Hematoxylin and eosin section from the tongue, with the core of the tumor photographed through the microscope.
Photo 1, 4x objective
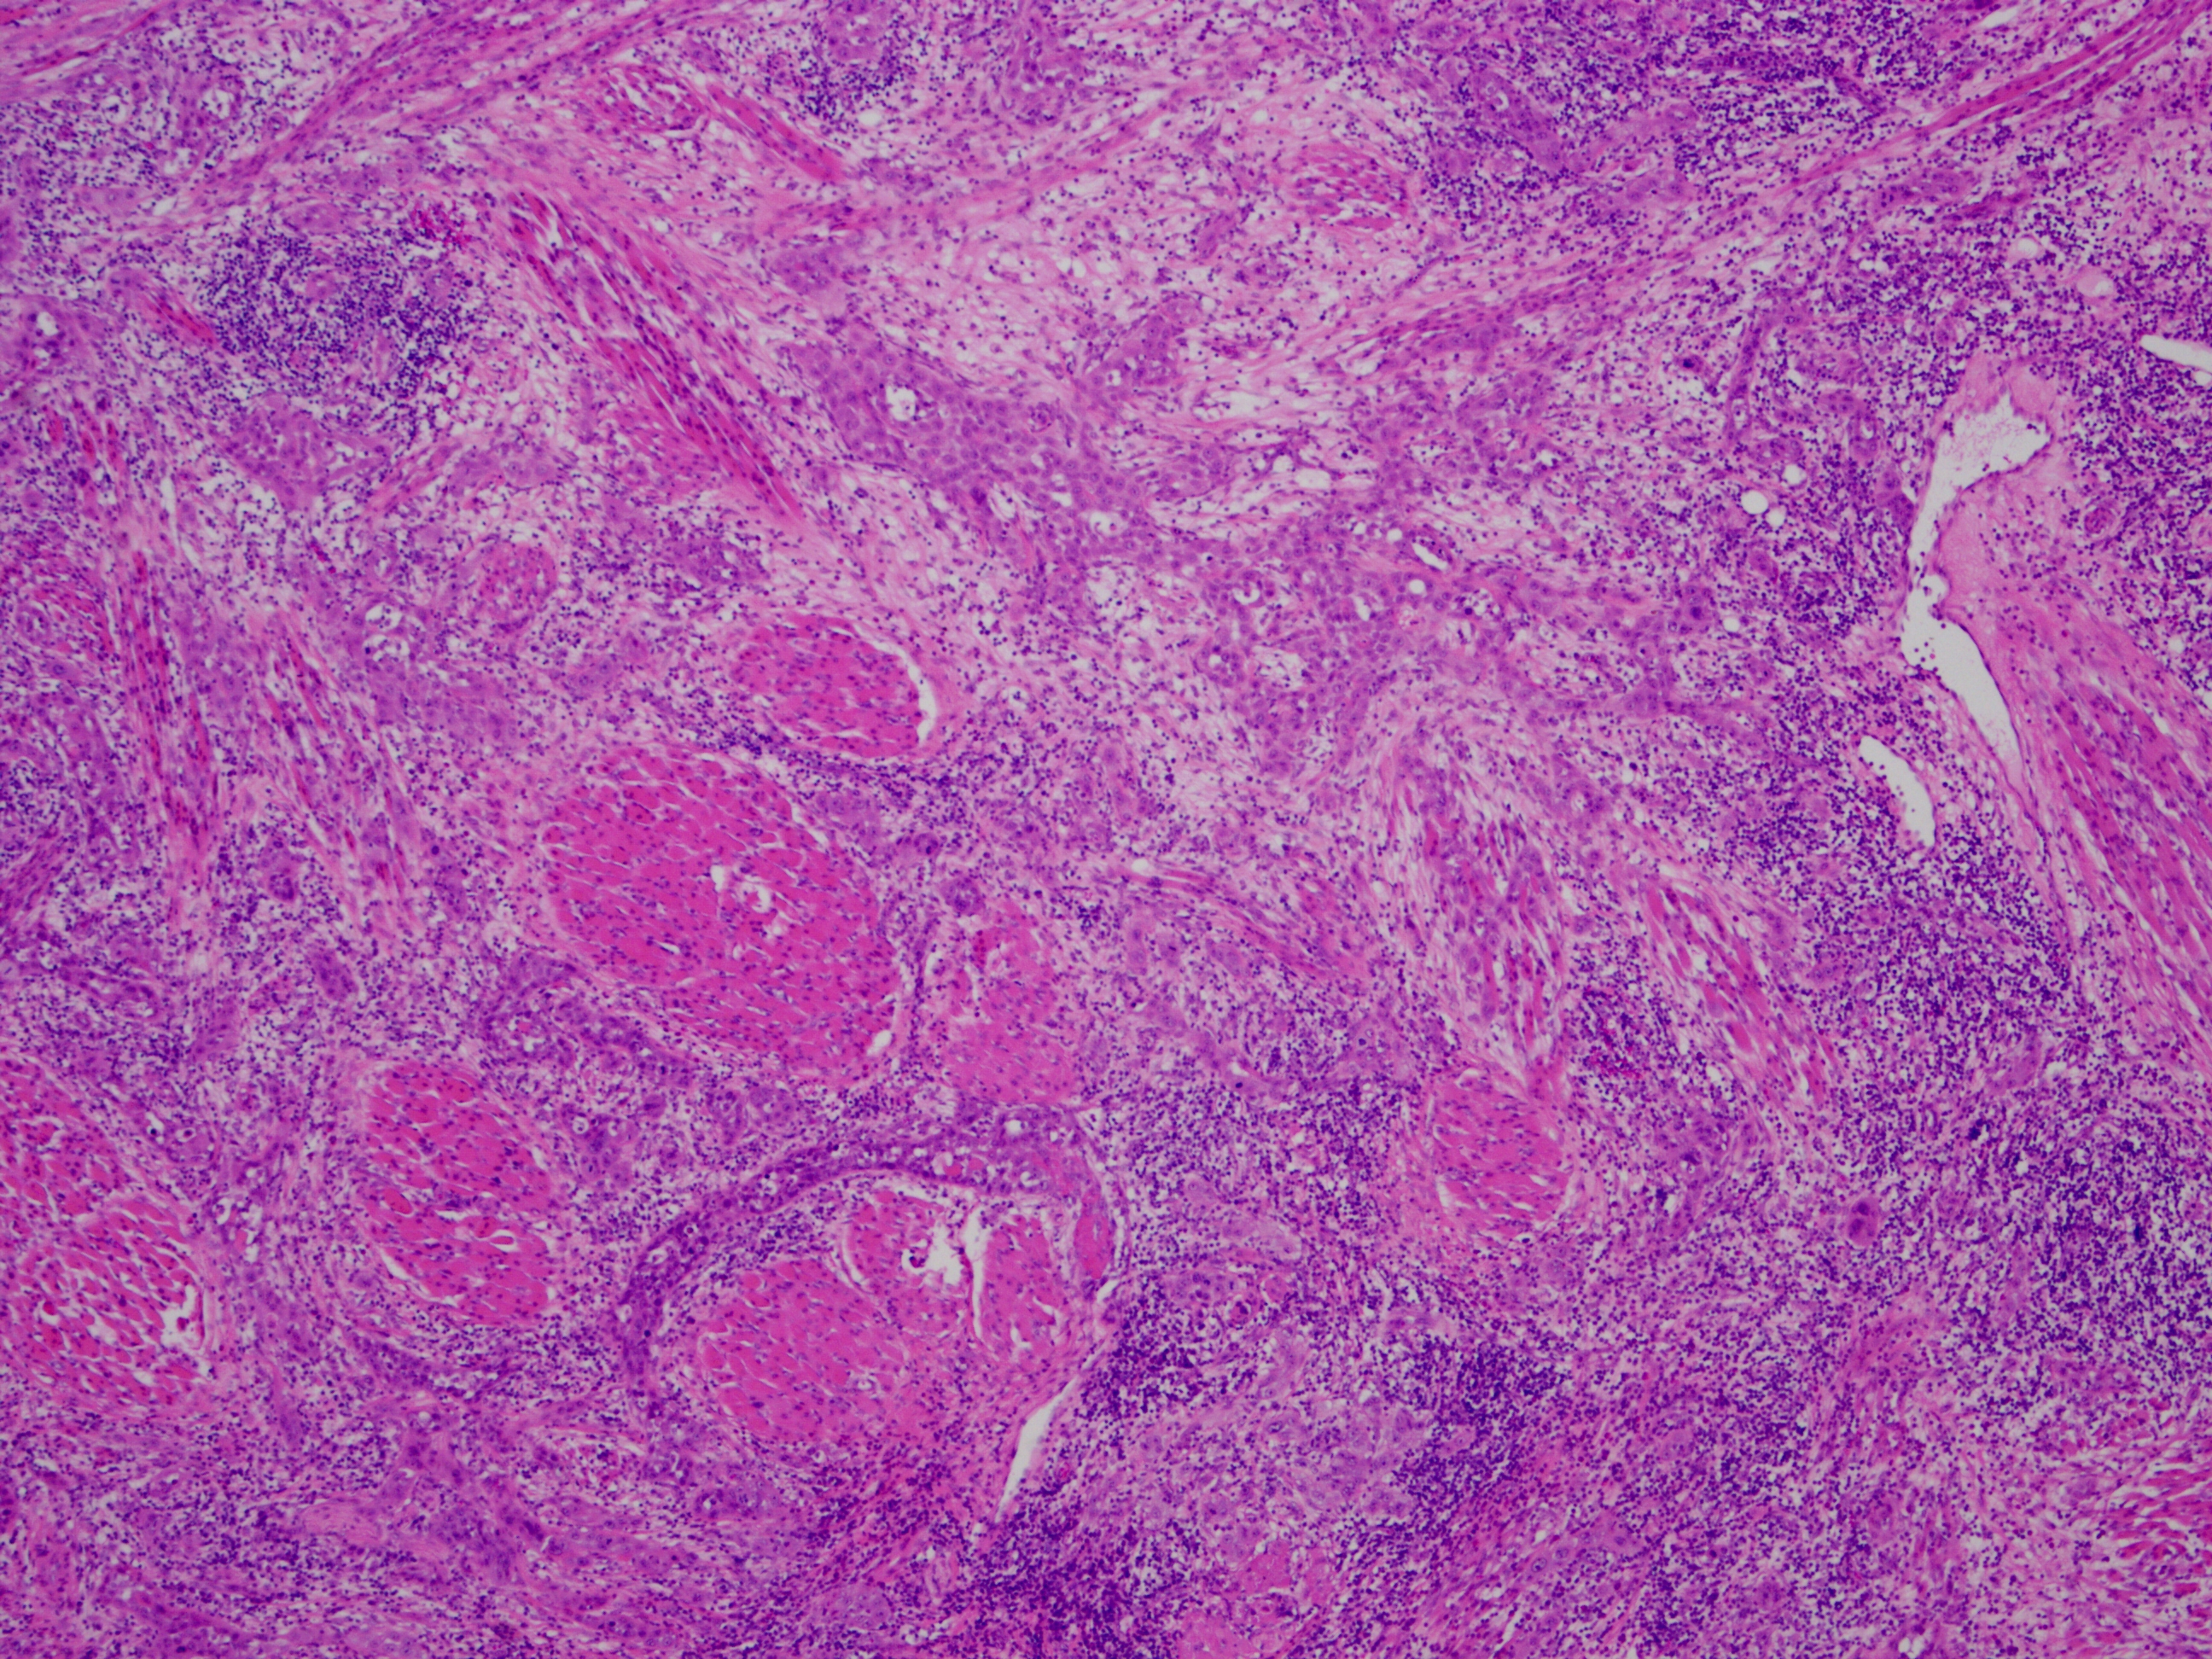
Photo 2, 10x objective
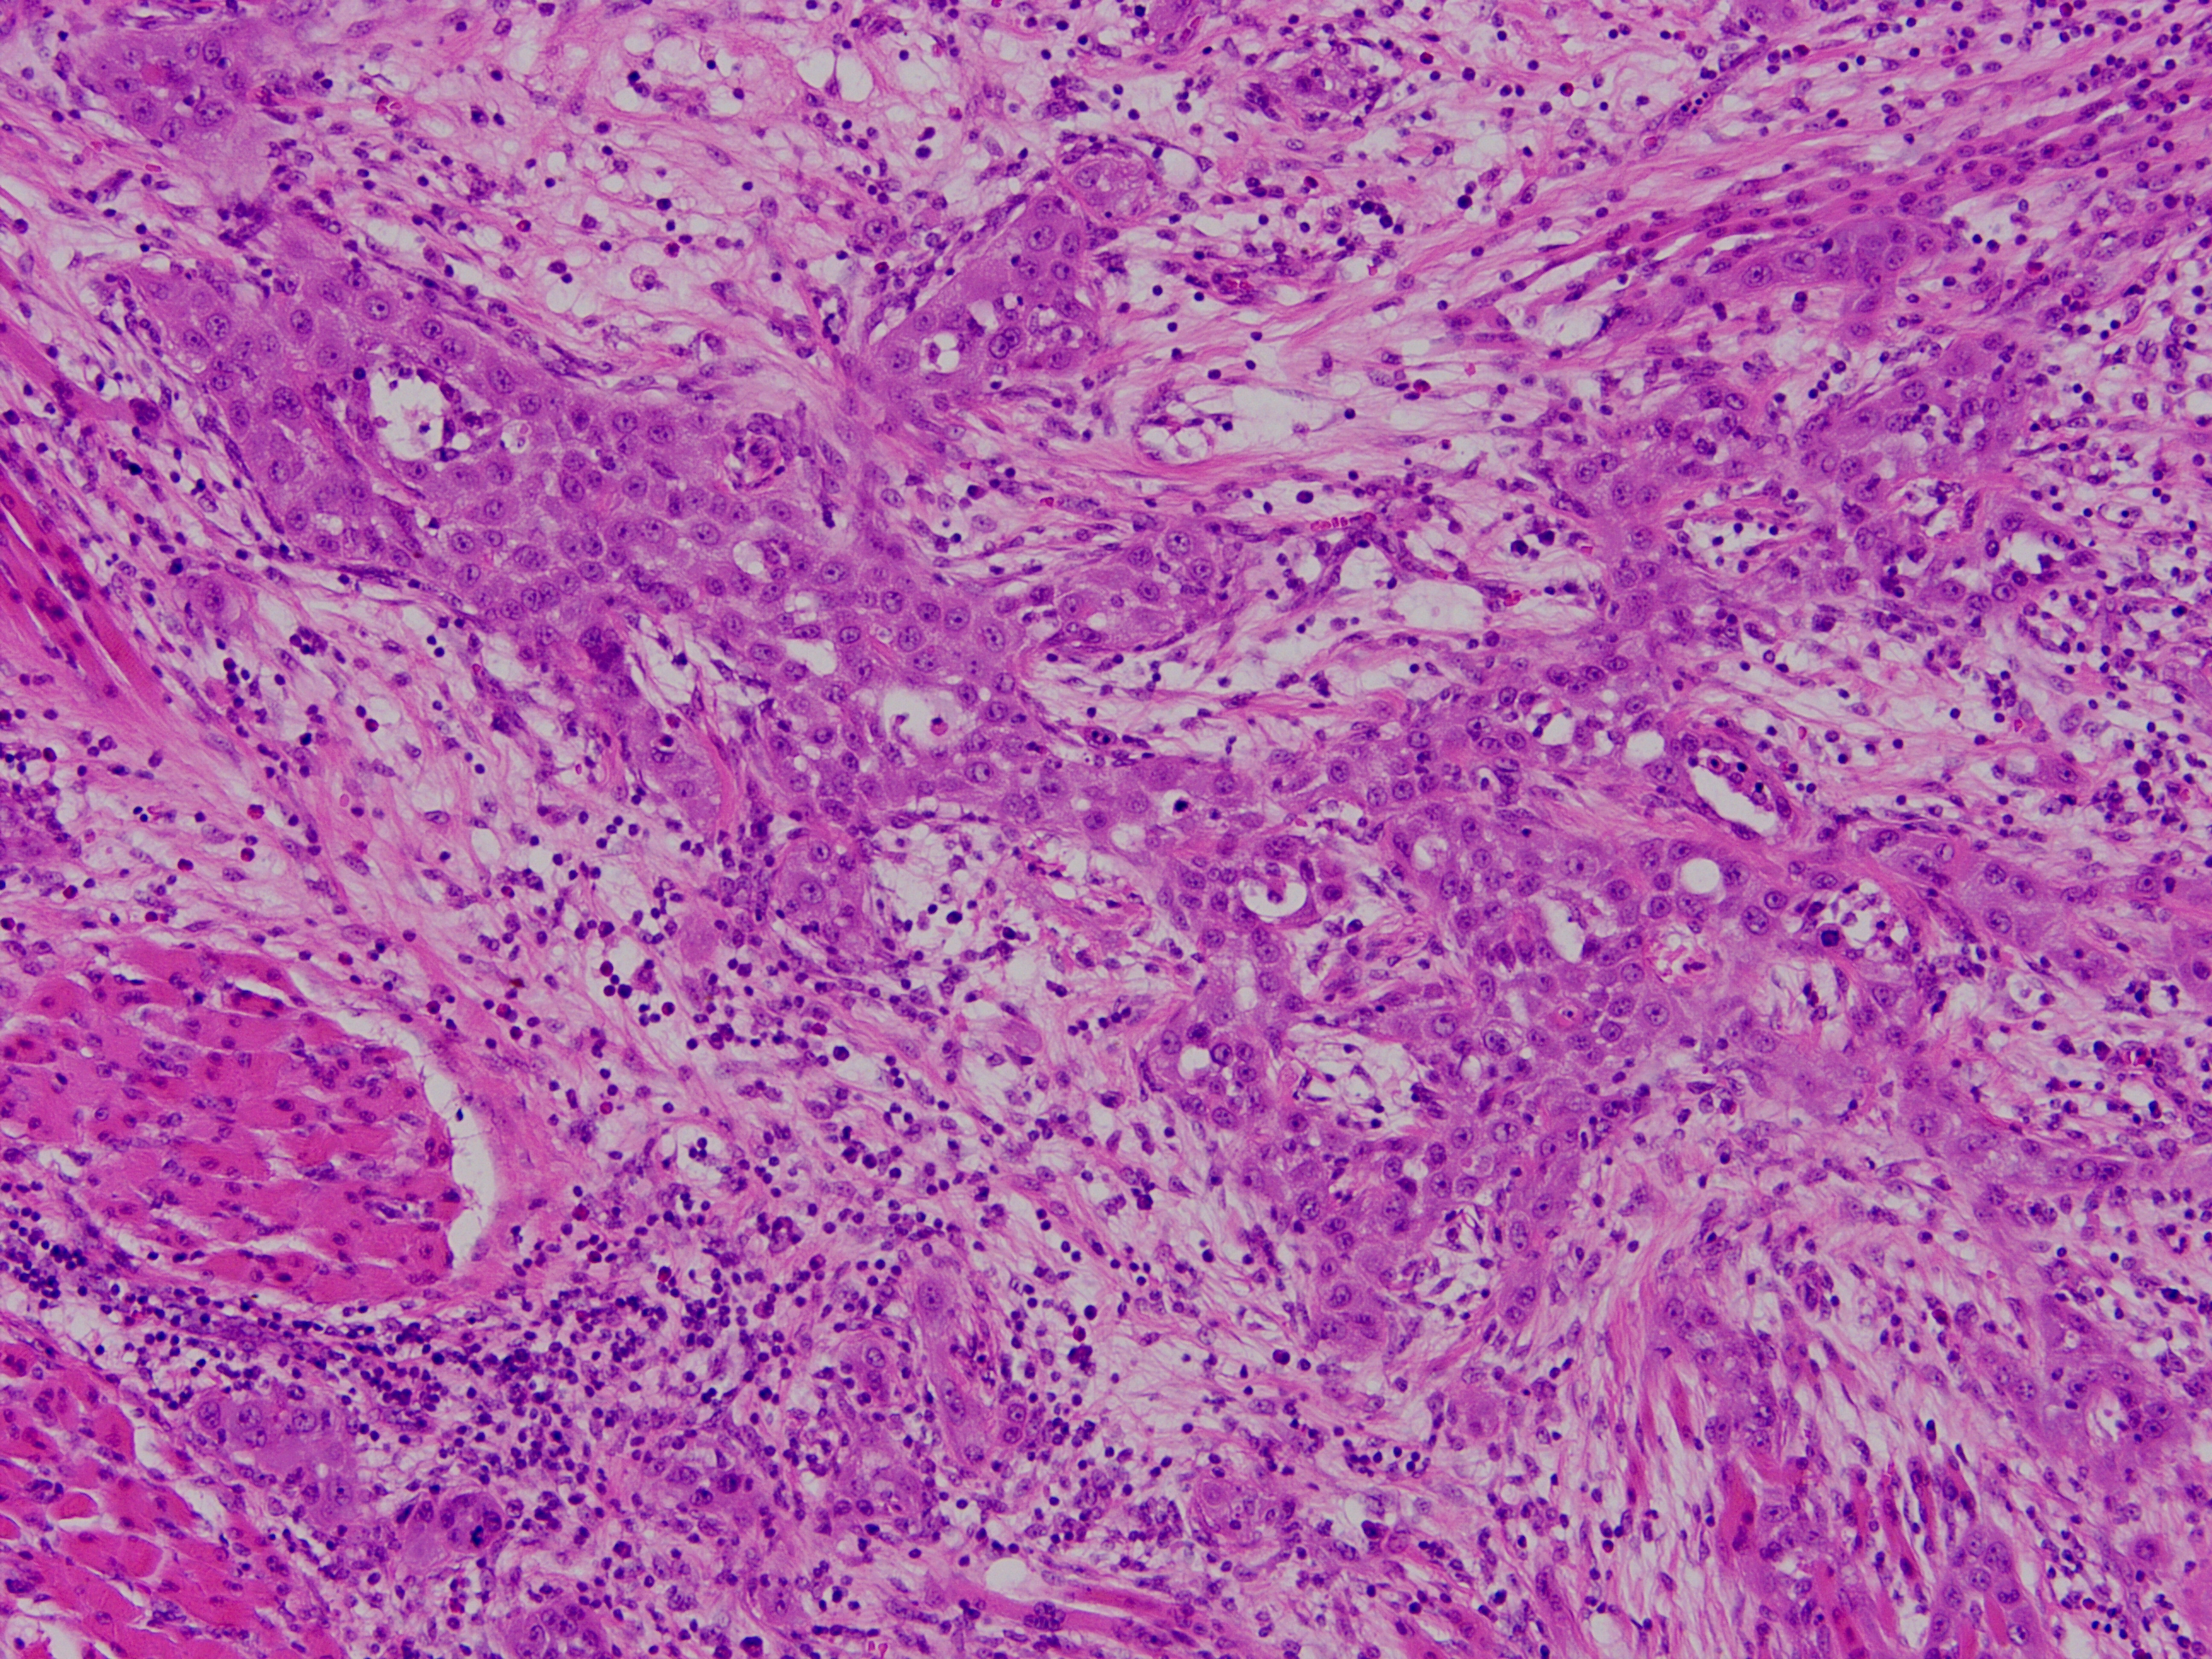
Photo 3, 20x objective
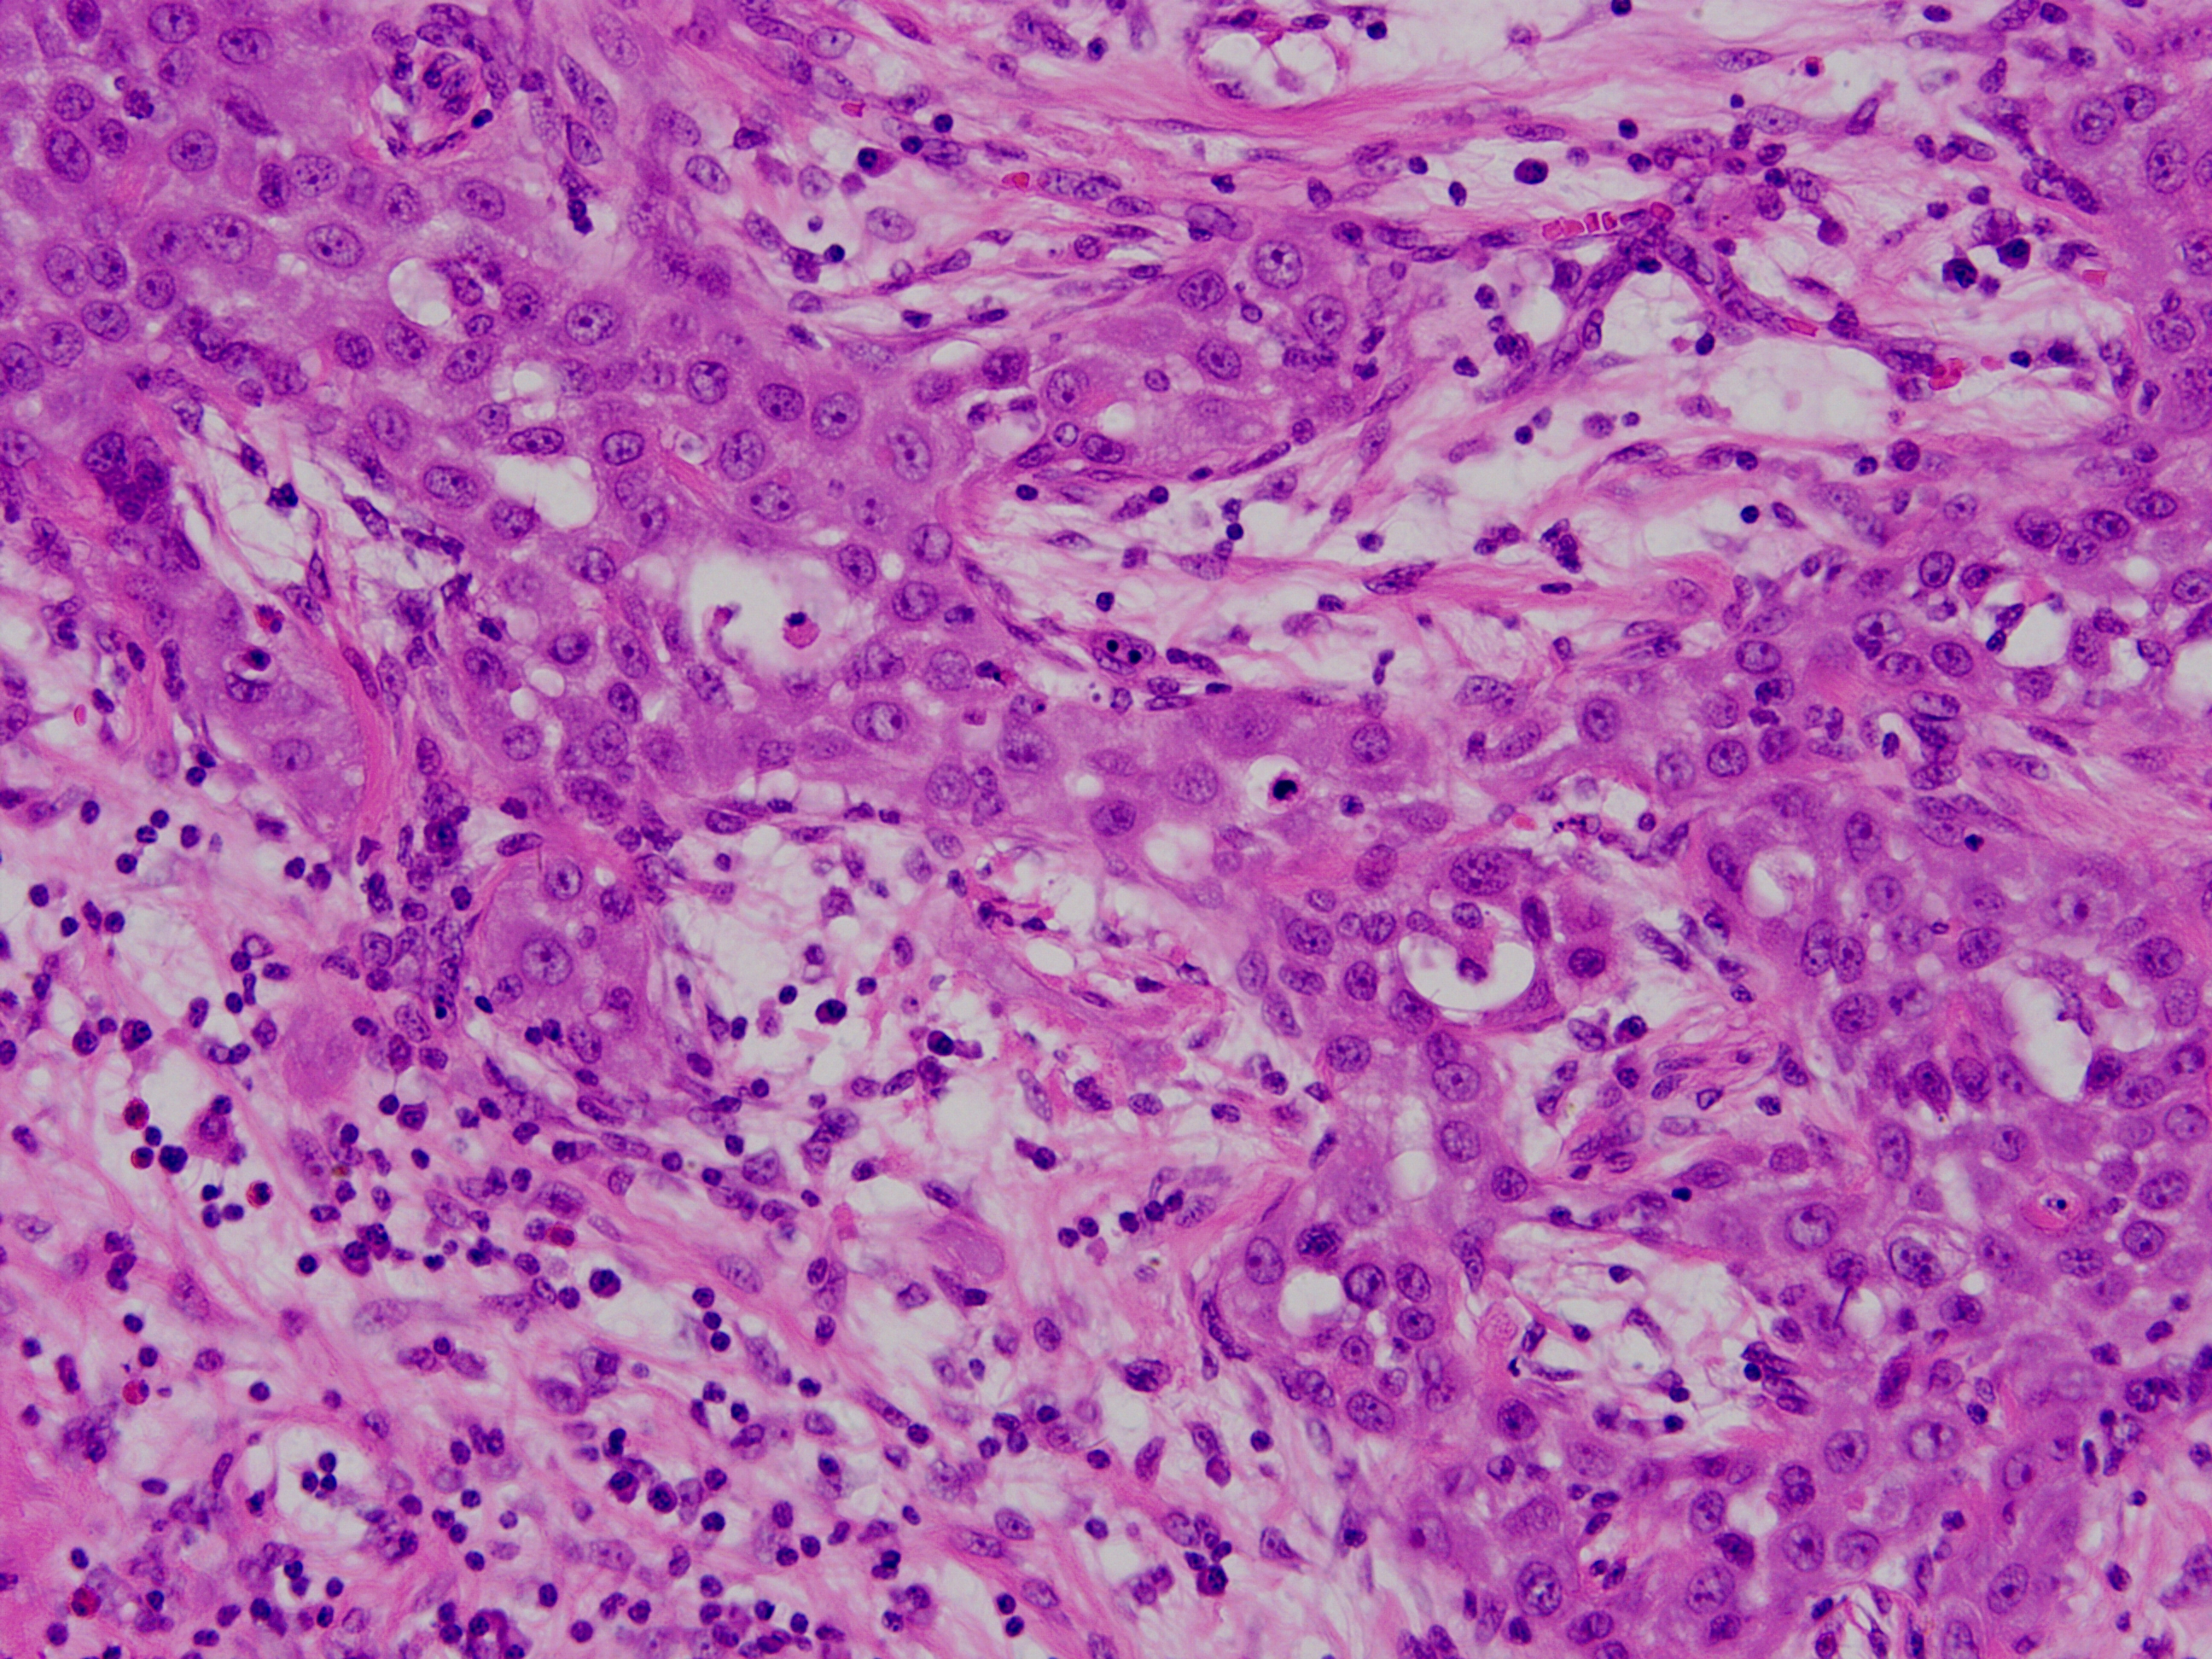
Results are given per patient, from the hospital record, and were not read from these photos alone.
Pathology gave a diagnosis of poorly differentiated oral squamous cell carcinoma. The record shows no vascular invasion, perineural invasion (PNI) or metastasis to head and neck lymph nodes. The record gives the surgical margin as clear of tumor.